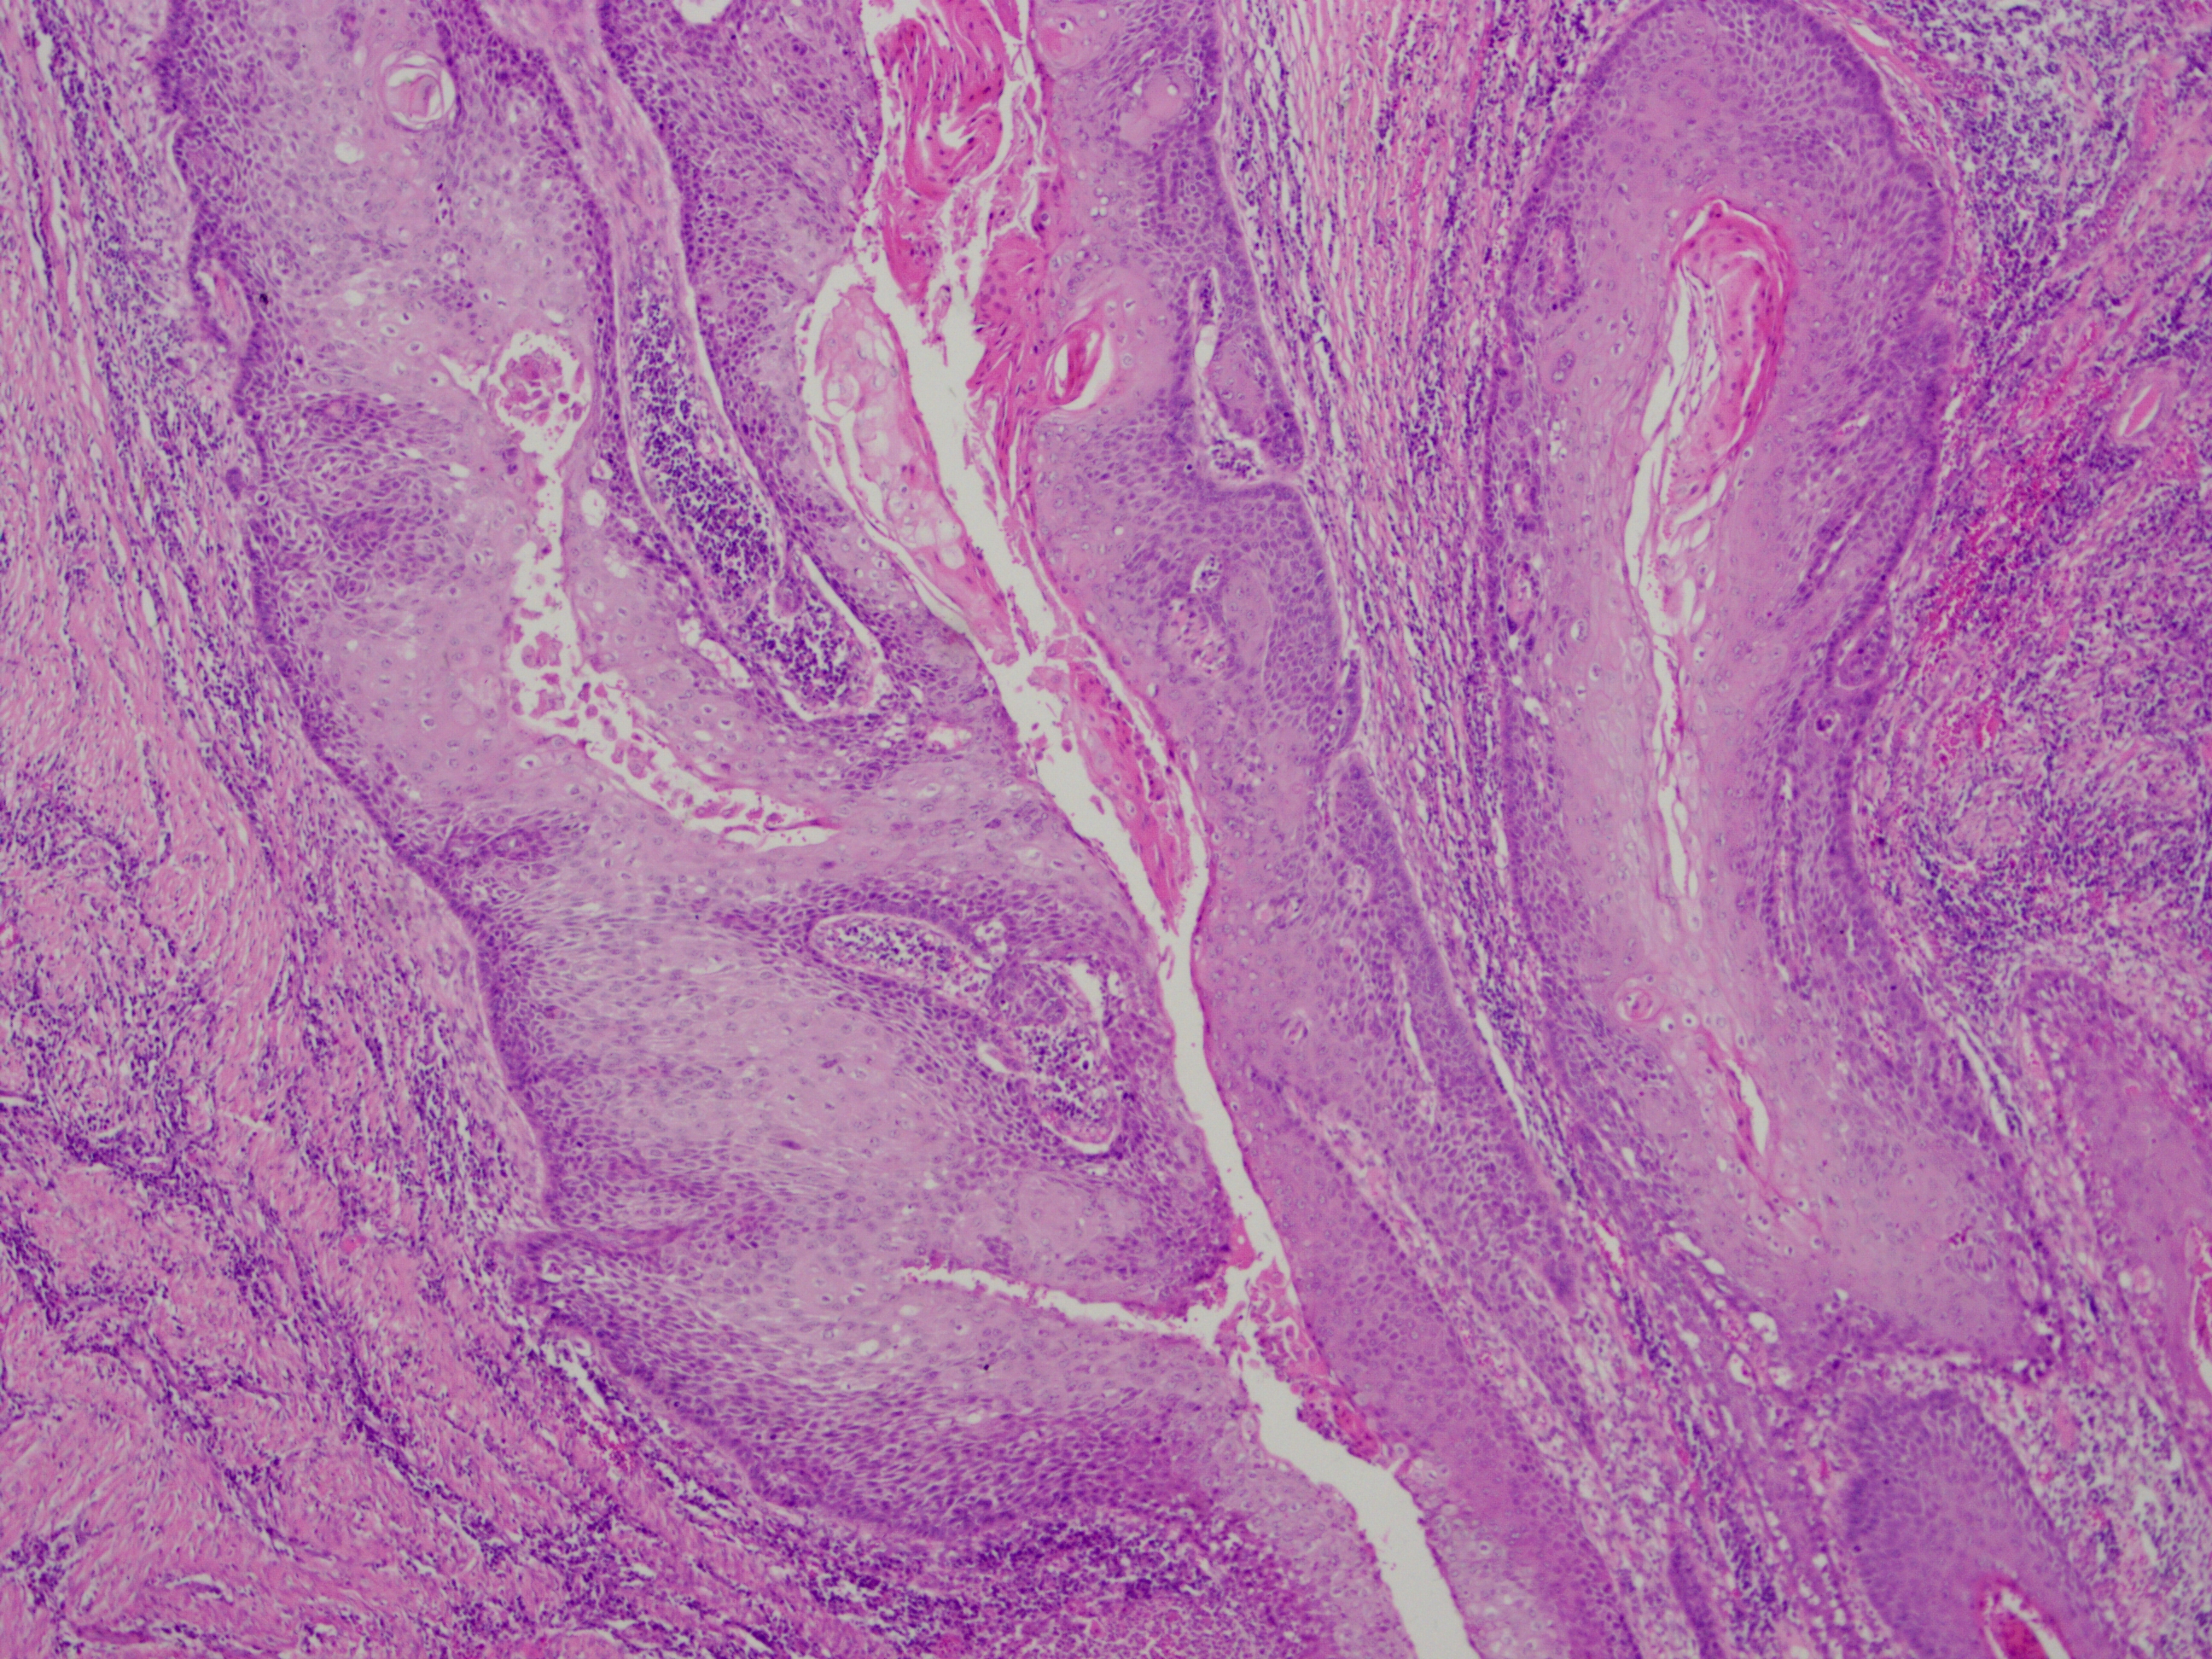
View 1: ×40.
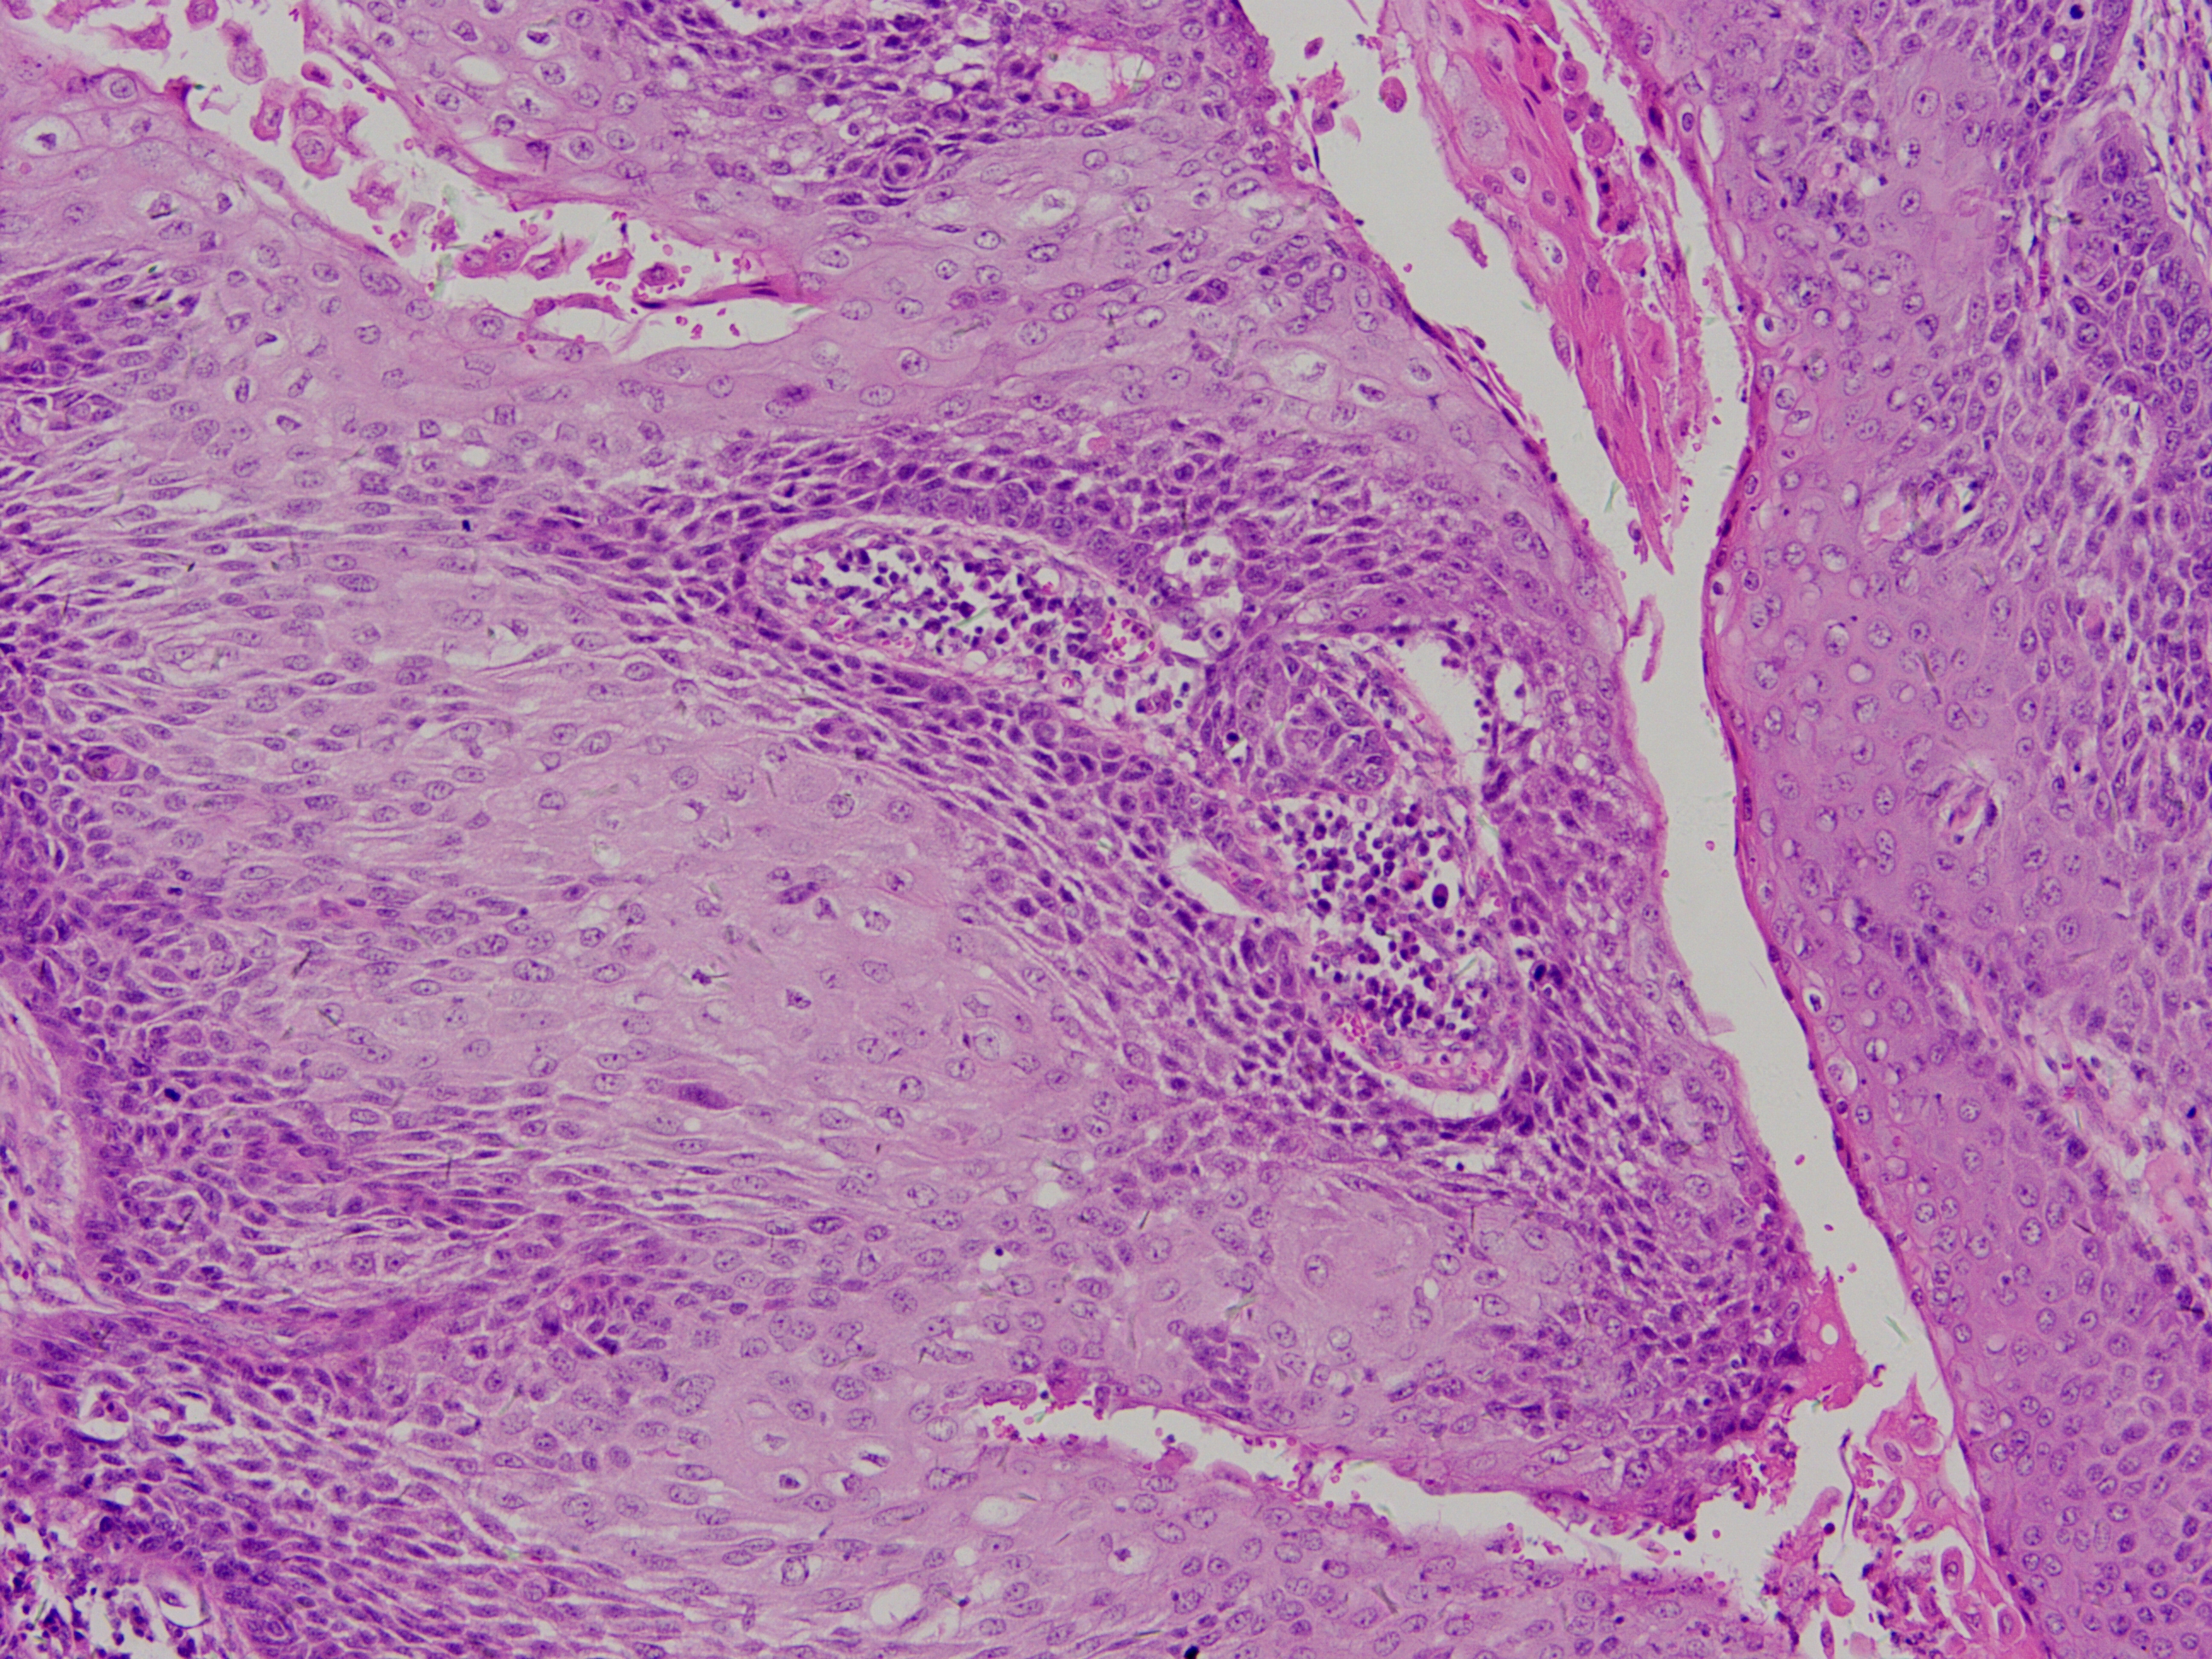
View 2: ×100.
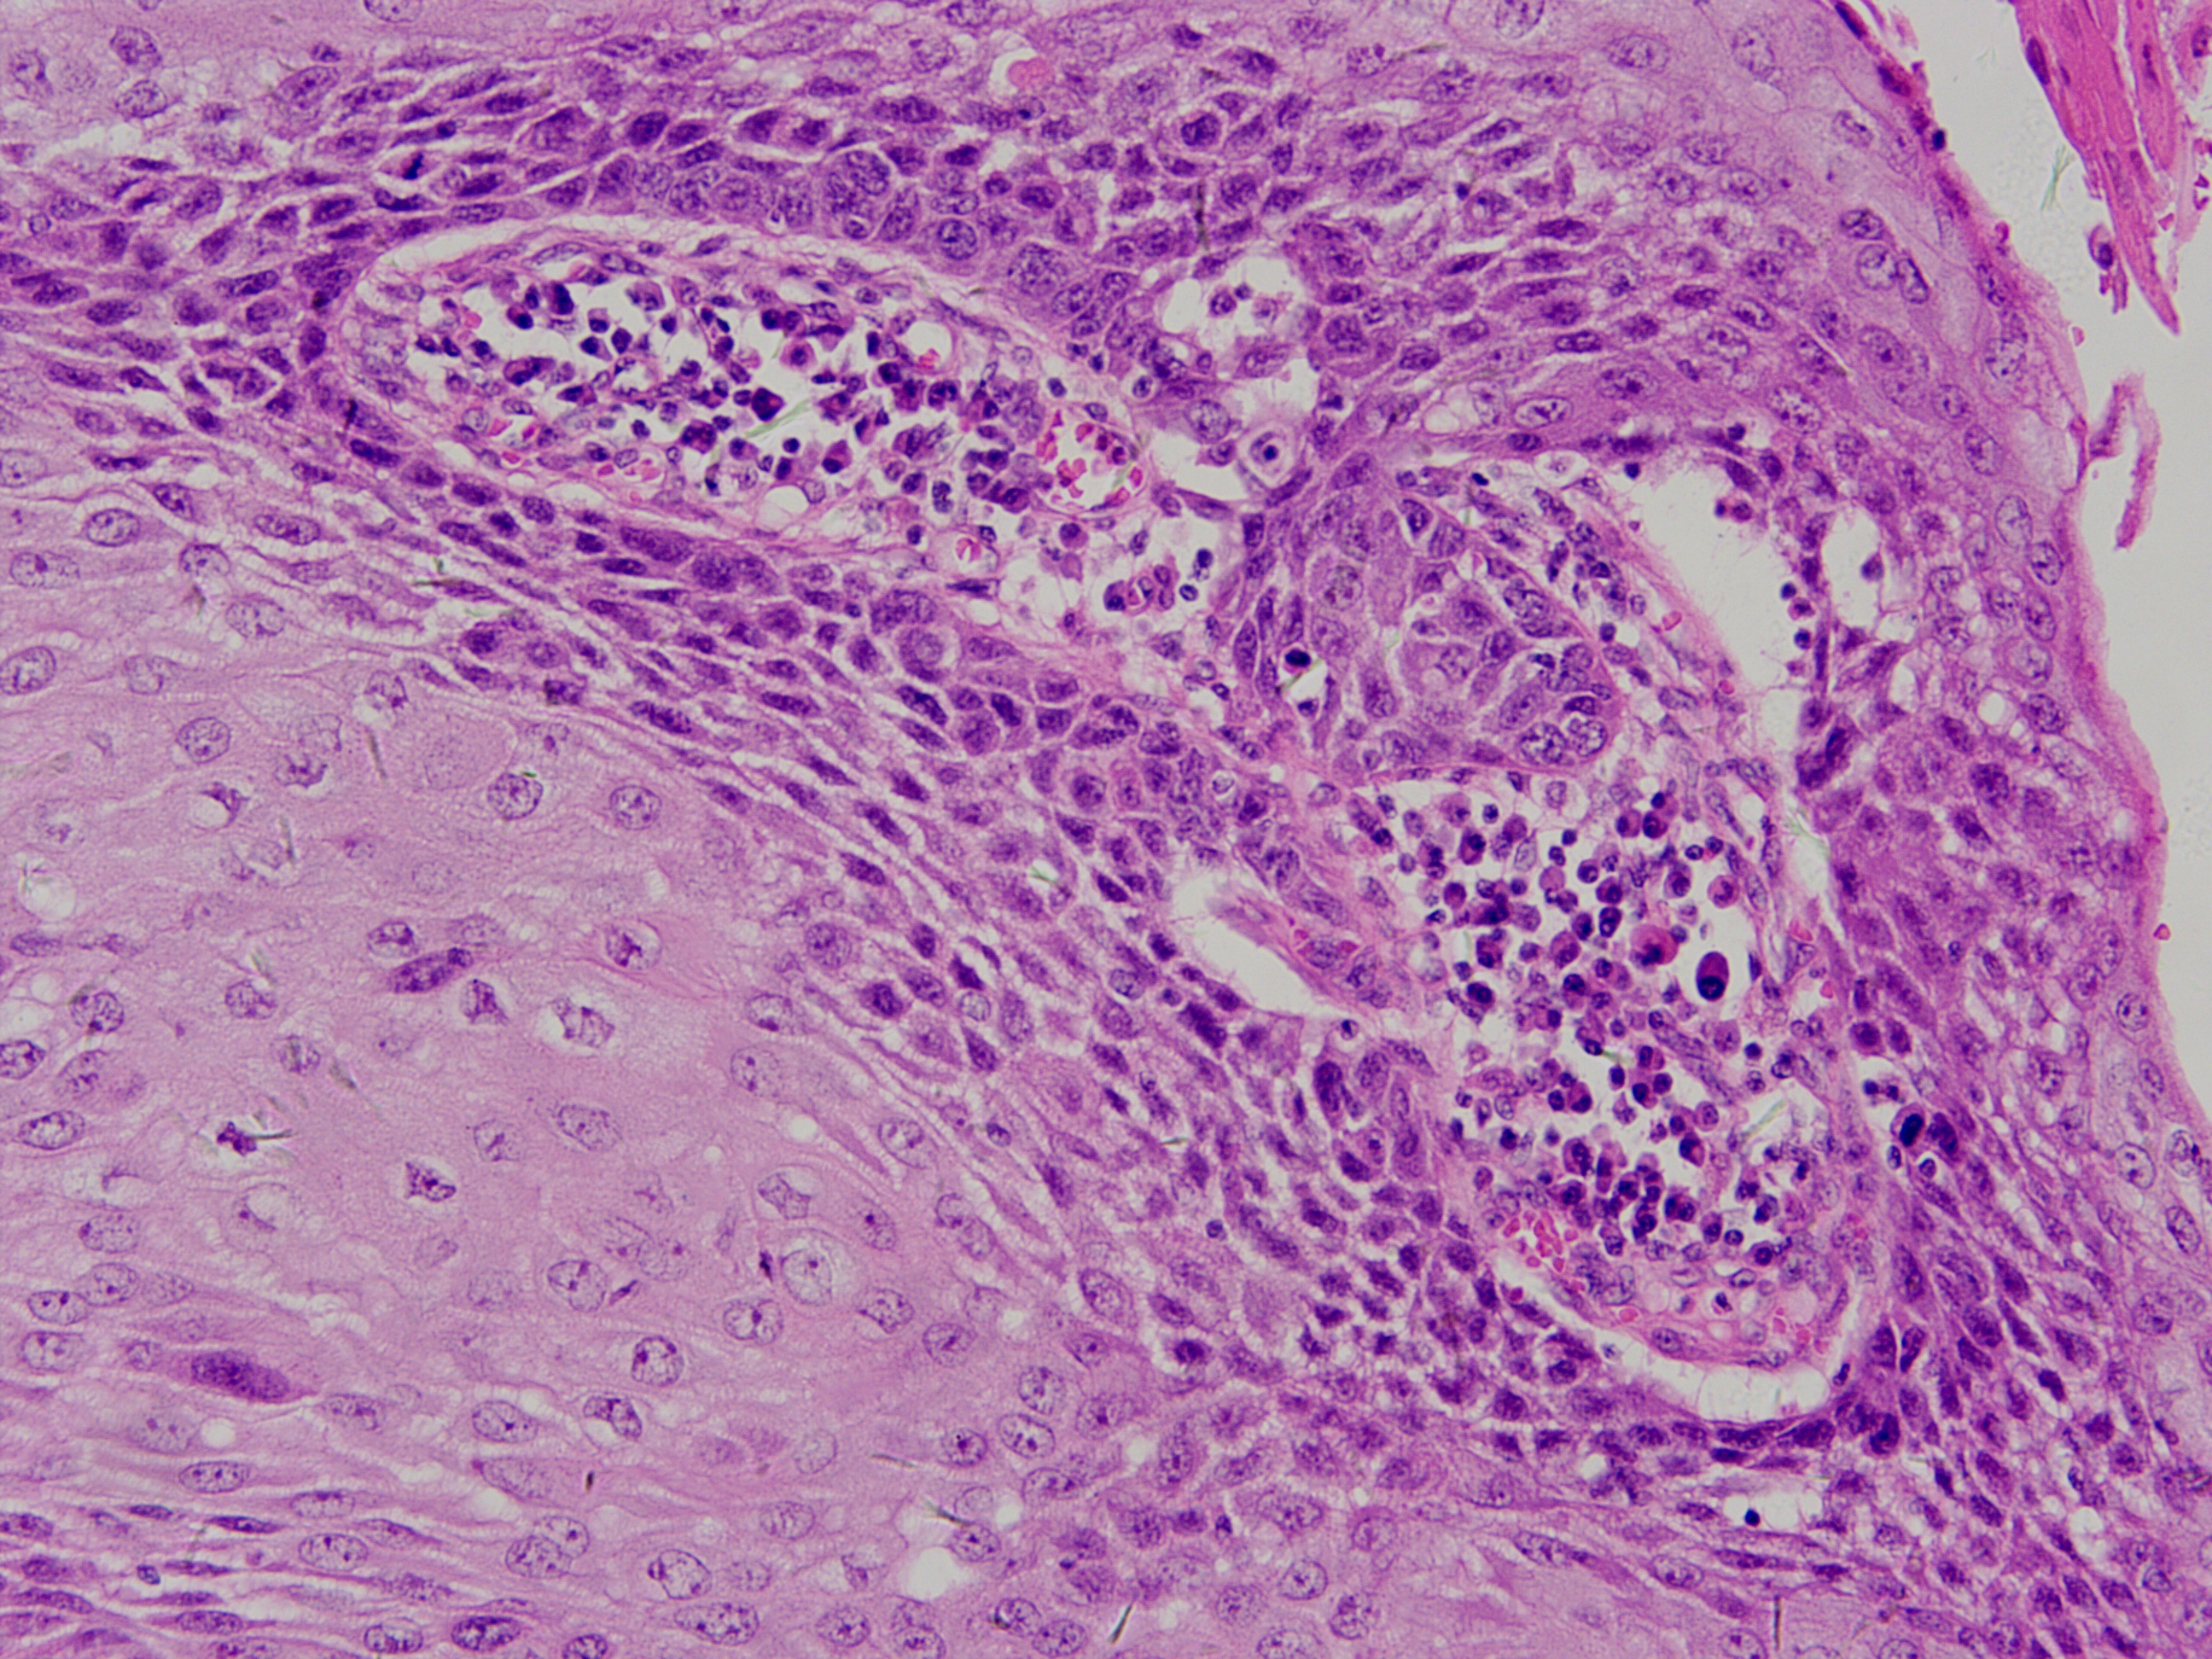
View 3: ×200.
Formalin-fixed, paraffin-embedded tissue from the tongue, stained with H&E; three views of one area from the lesion.
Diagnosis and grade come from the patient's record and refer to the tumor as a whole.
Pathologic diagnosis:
Oral squamous cell carcinoma, moderately differentiated.